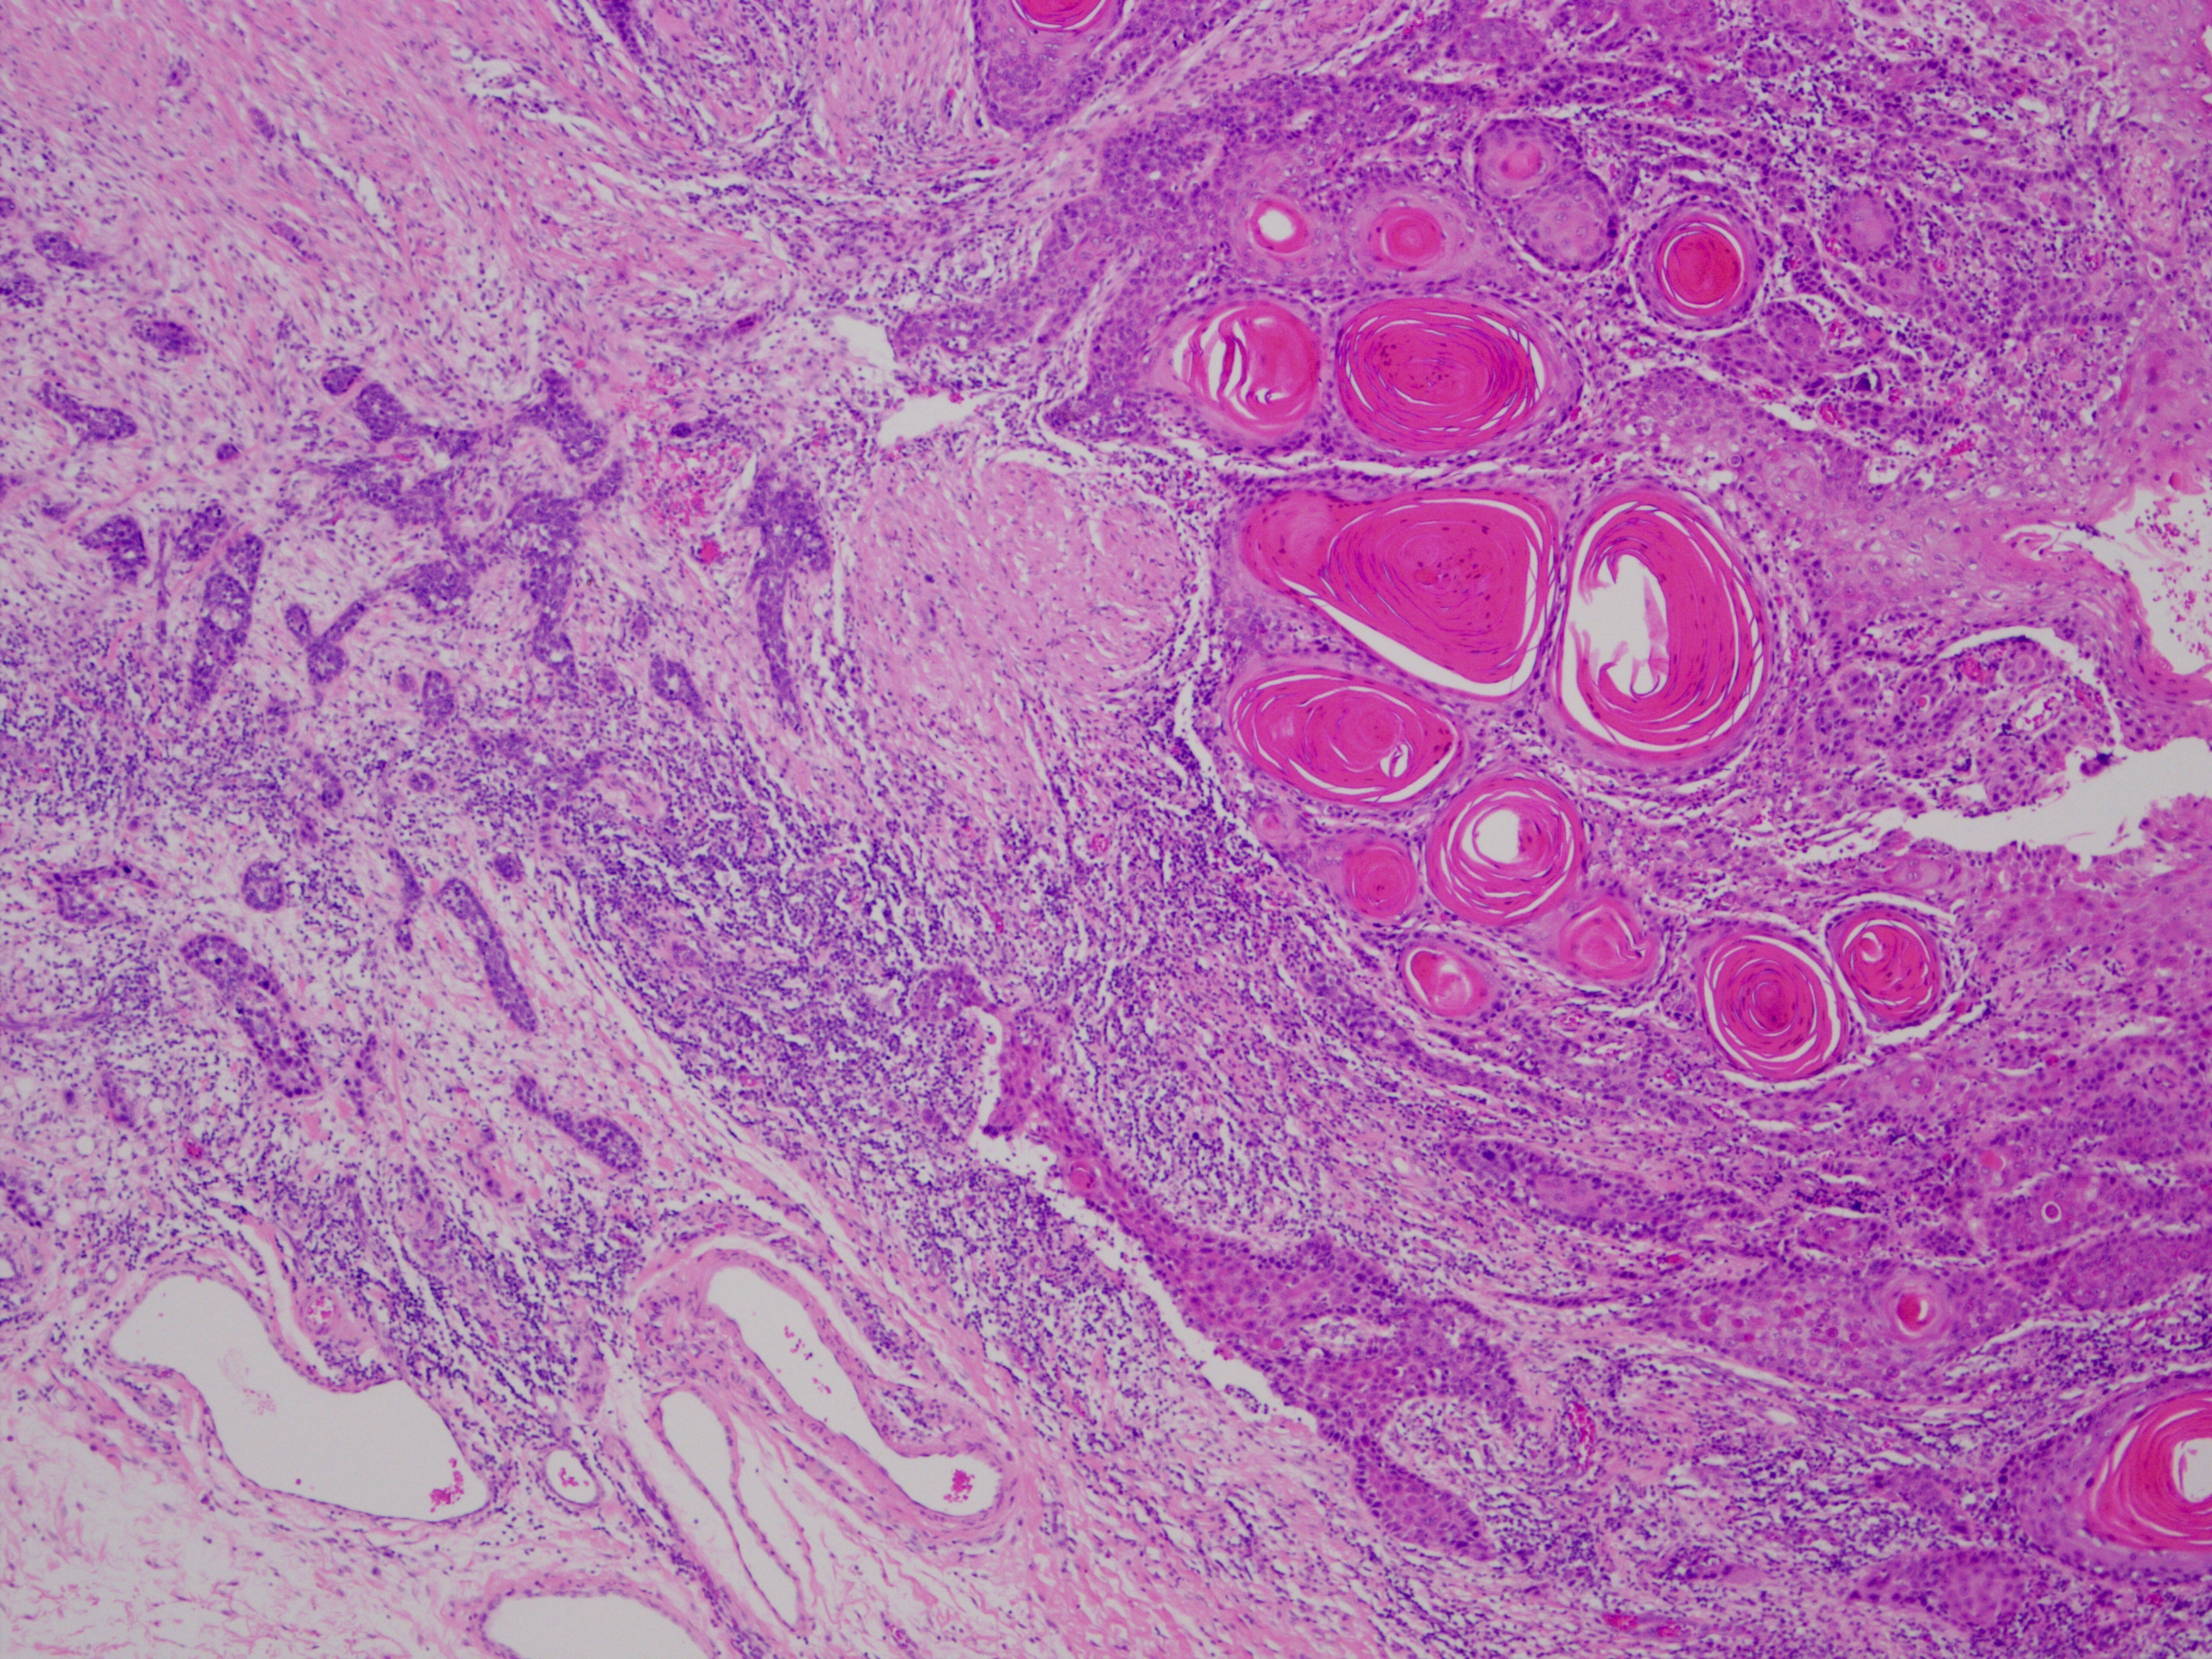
(H&E, total magnification 40×)
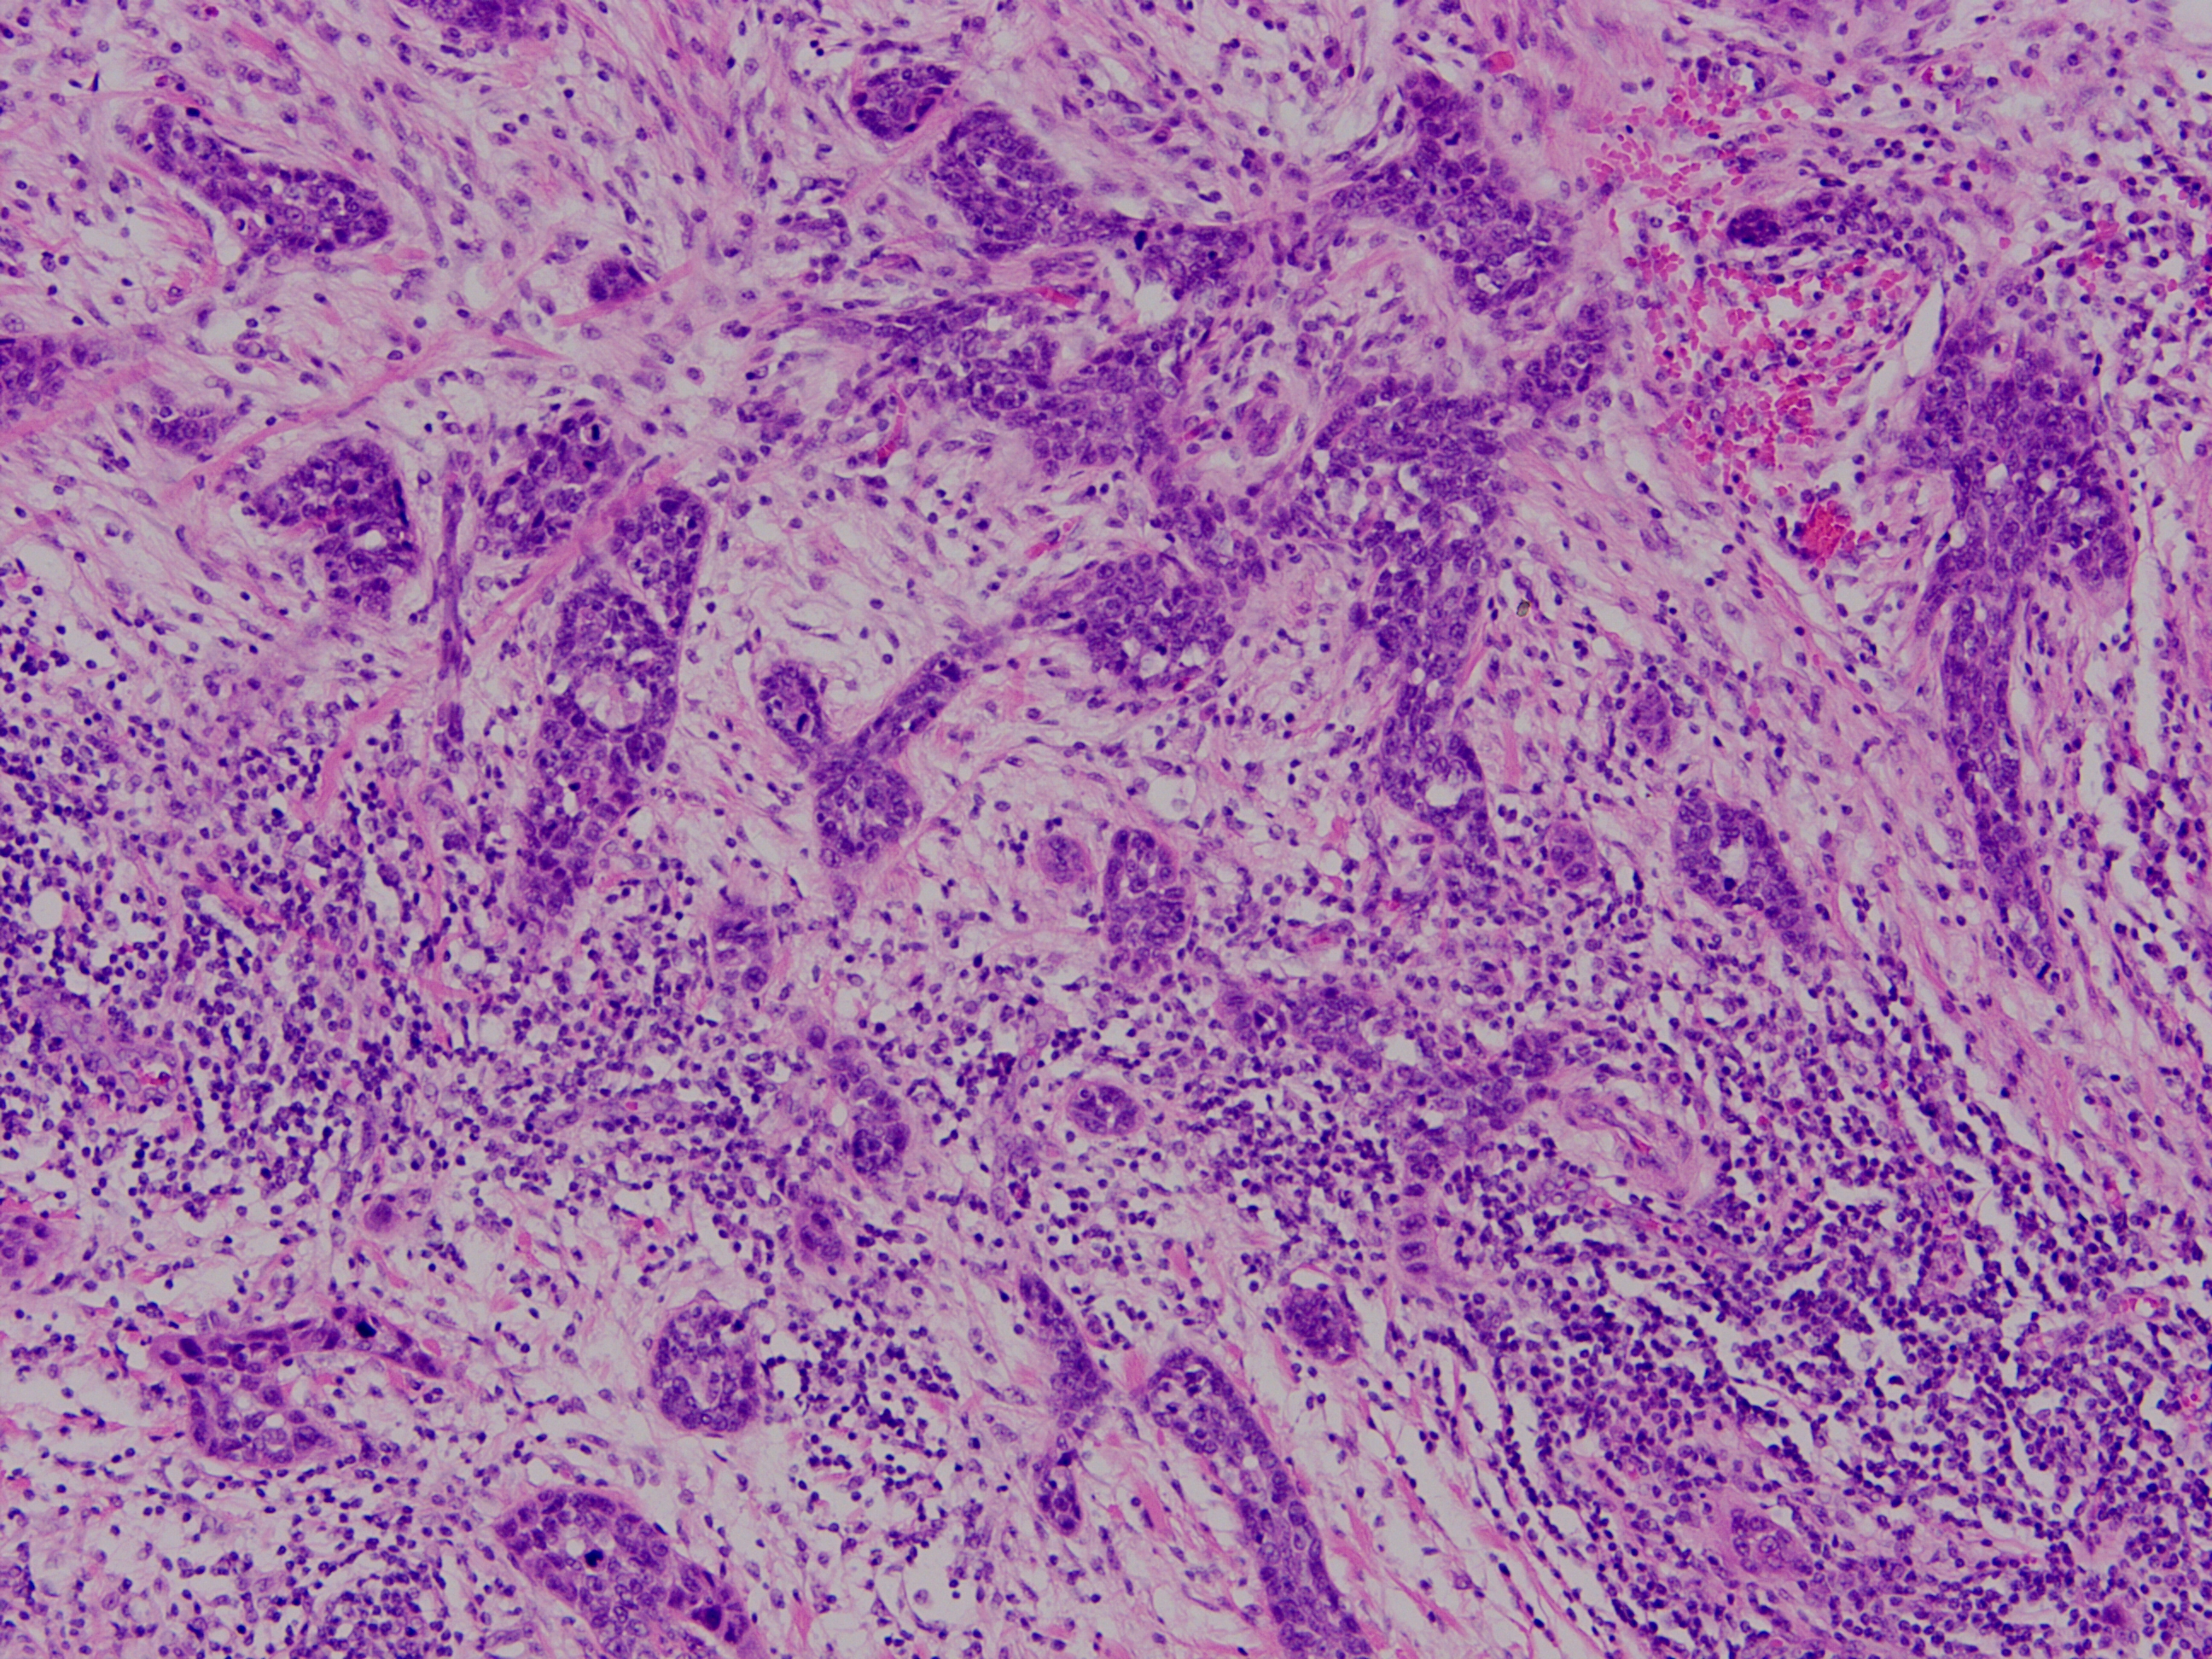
(H&E, total magnification 100×)
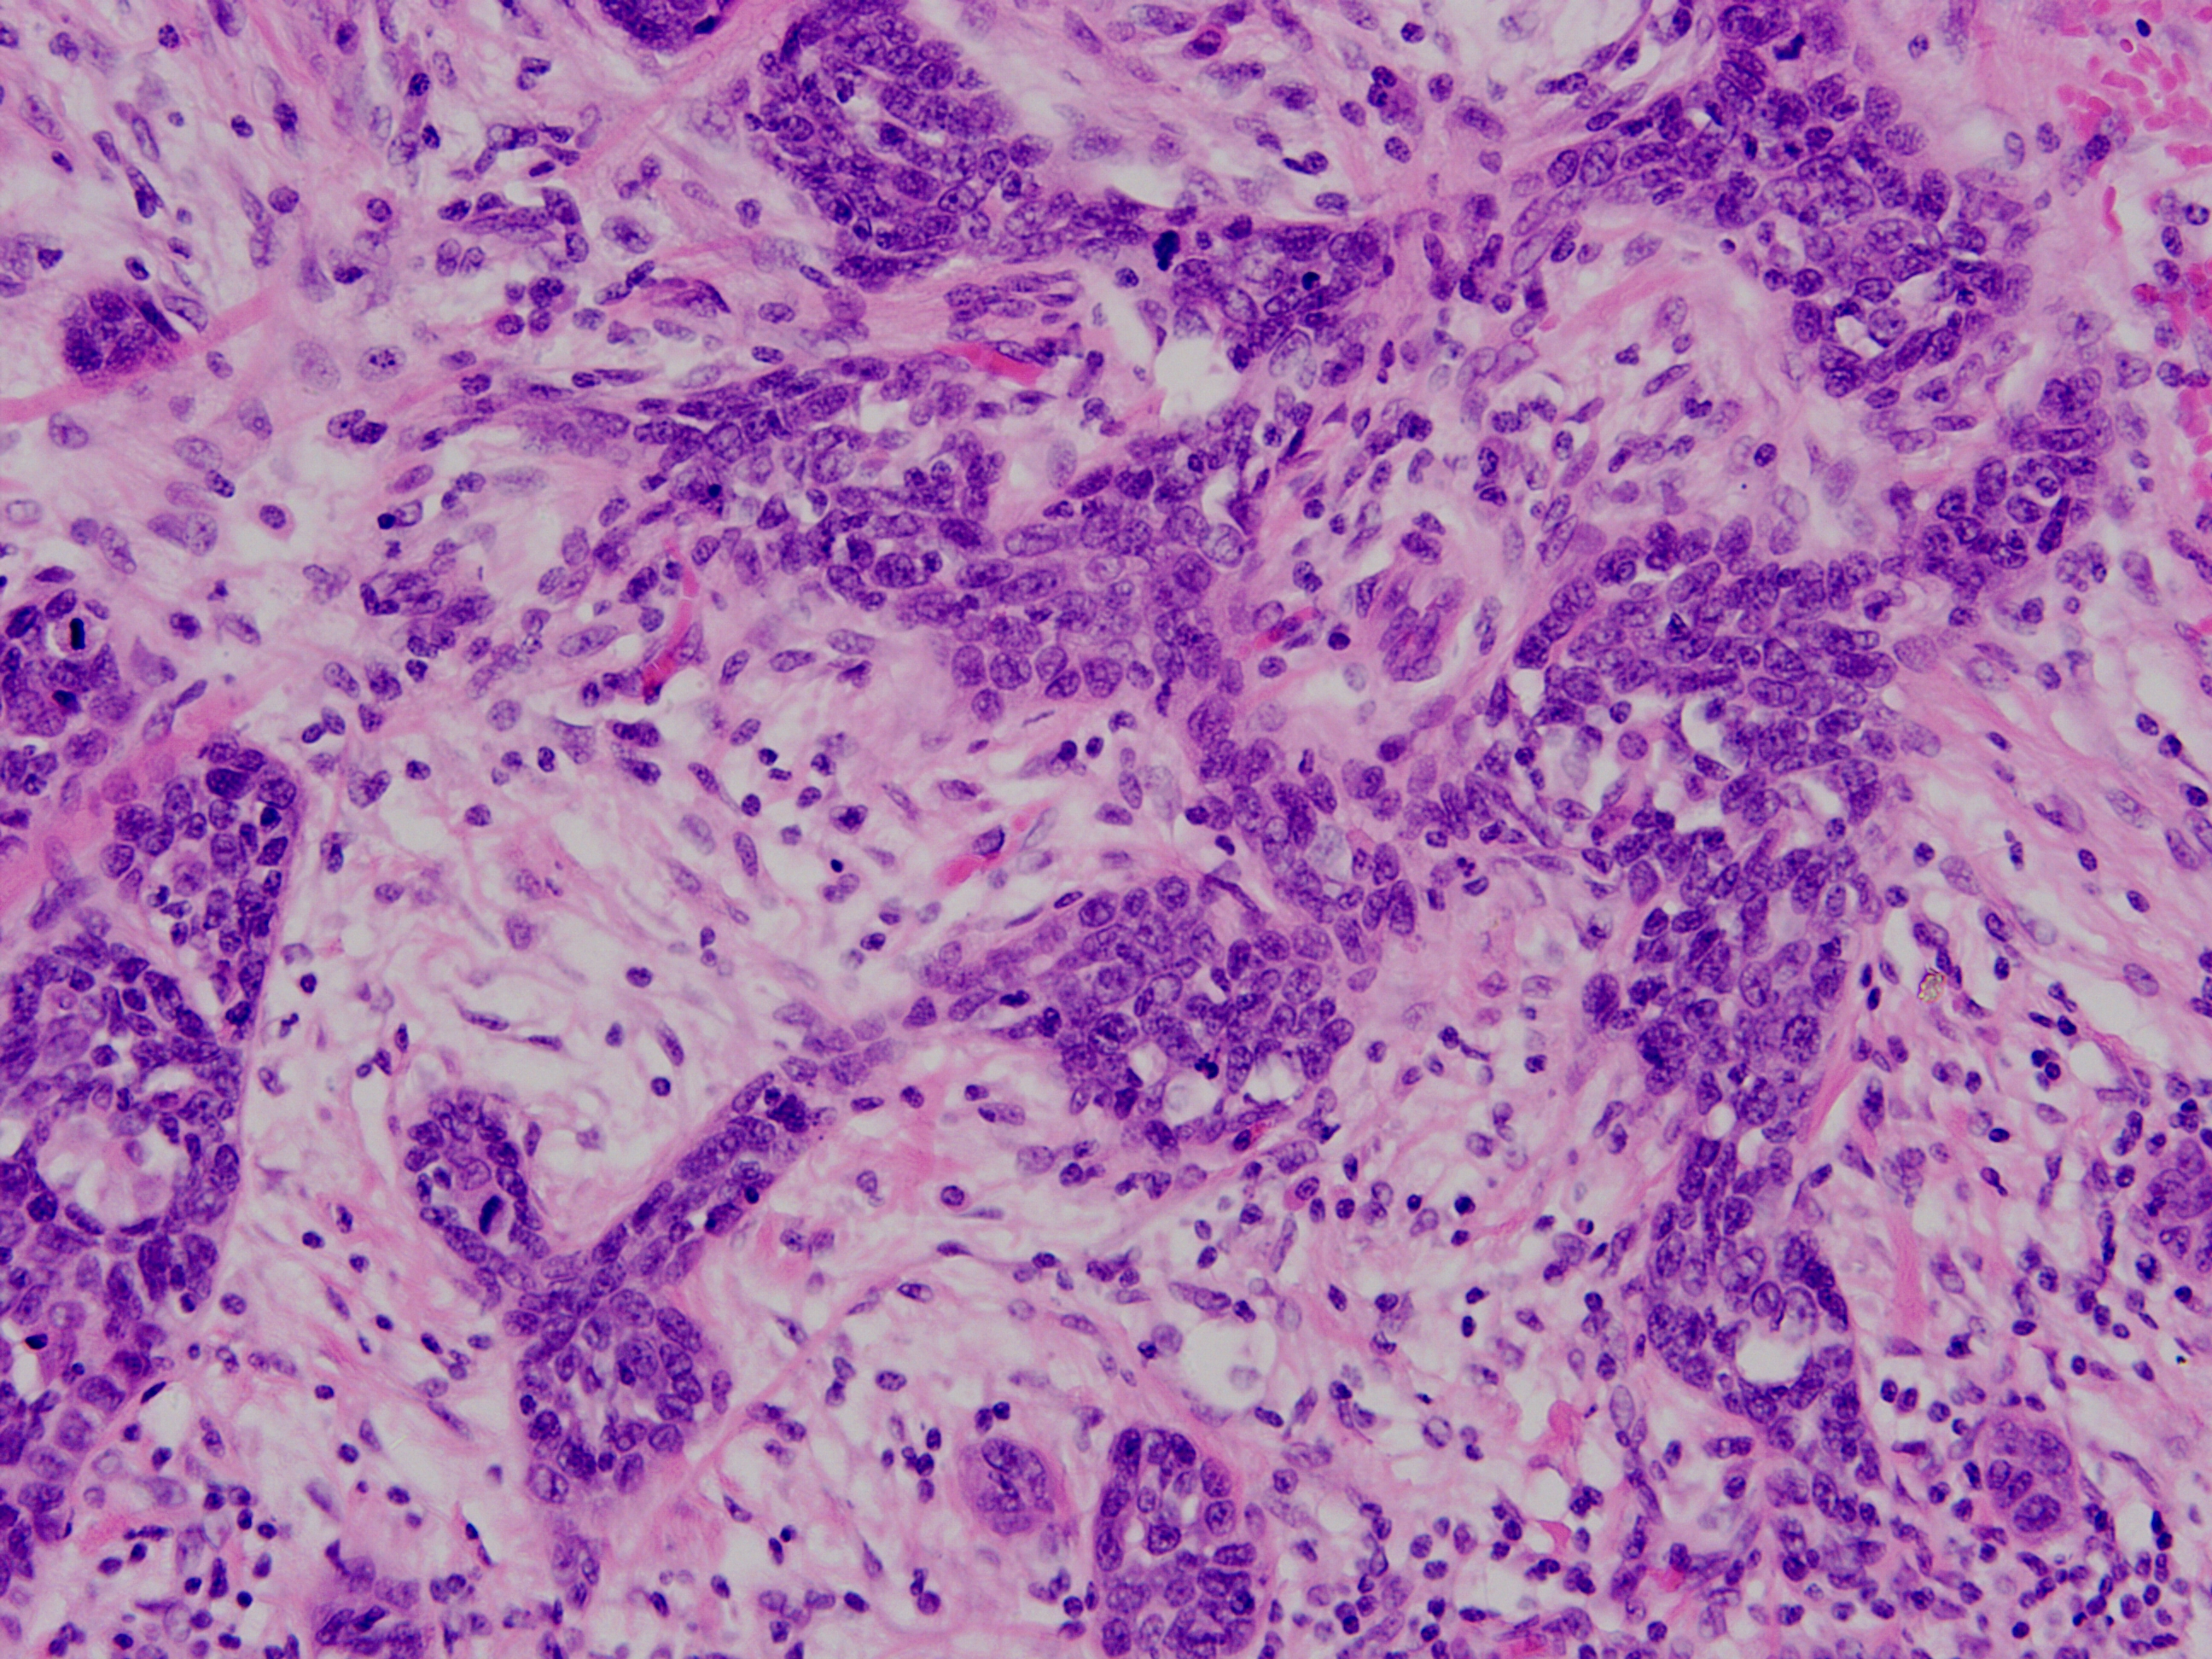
(H&E, total magnification 200×)
Light microscopy, hematoxylin and eosin stain, tissue from the tongue. In view is the center of the lesion.
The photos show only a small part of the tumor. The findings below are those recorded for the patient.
Diagnosis: oral squamous cell carcinoma
Differentiation: poorly differentiated
Vascular invasion: not recorded
Perineural invasion: recorded
Lymph node metastasis: recorded
Resection margin: clear of tumor